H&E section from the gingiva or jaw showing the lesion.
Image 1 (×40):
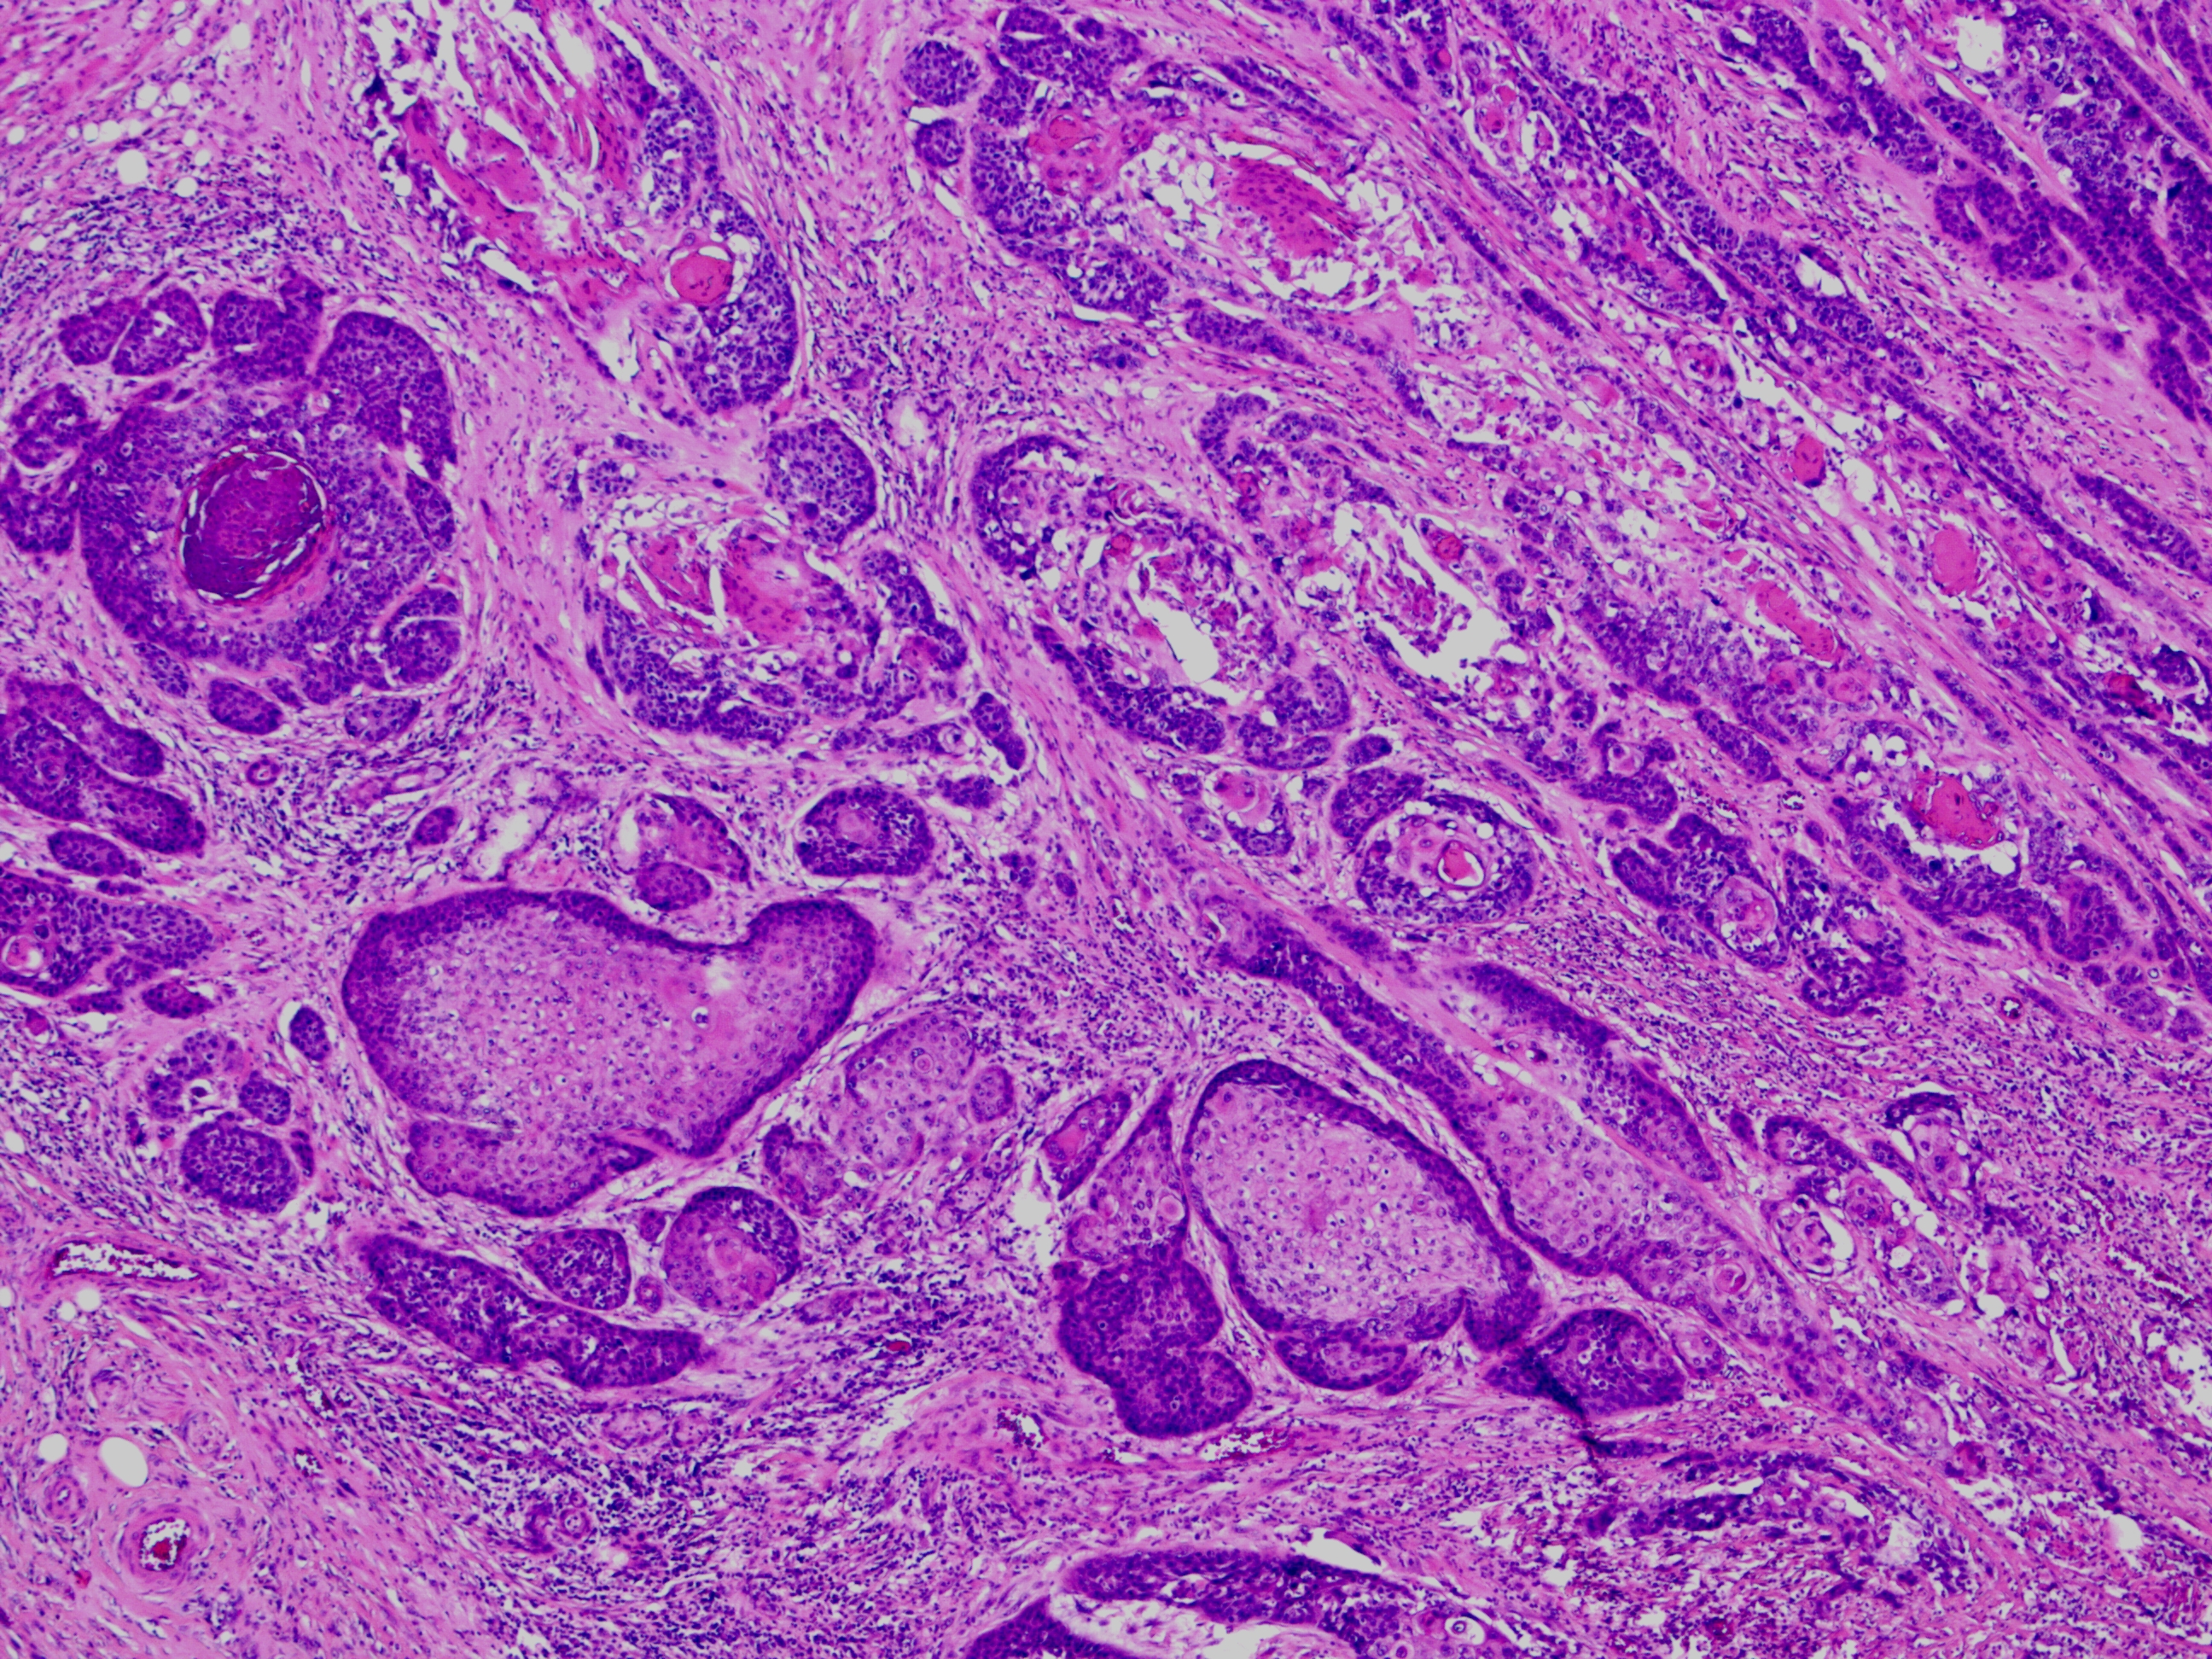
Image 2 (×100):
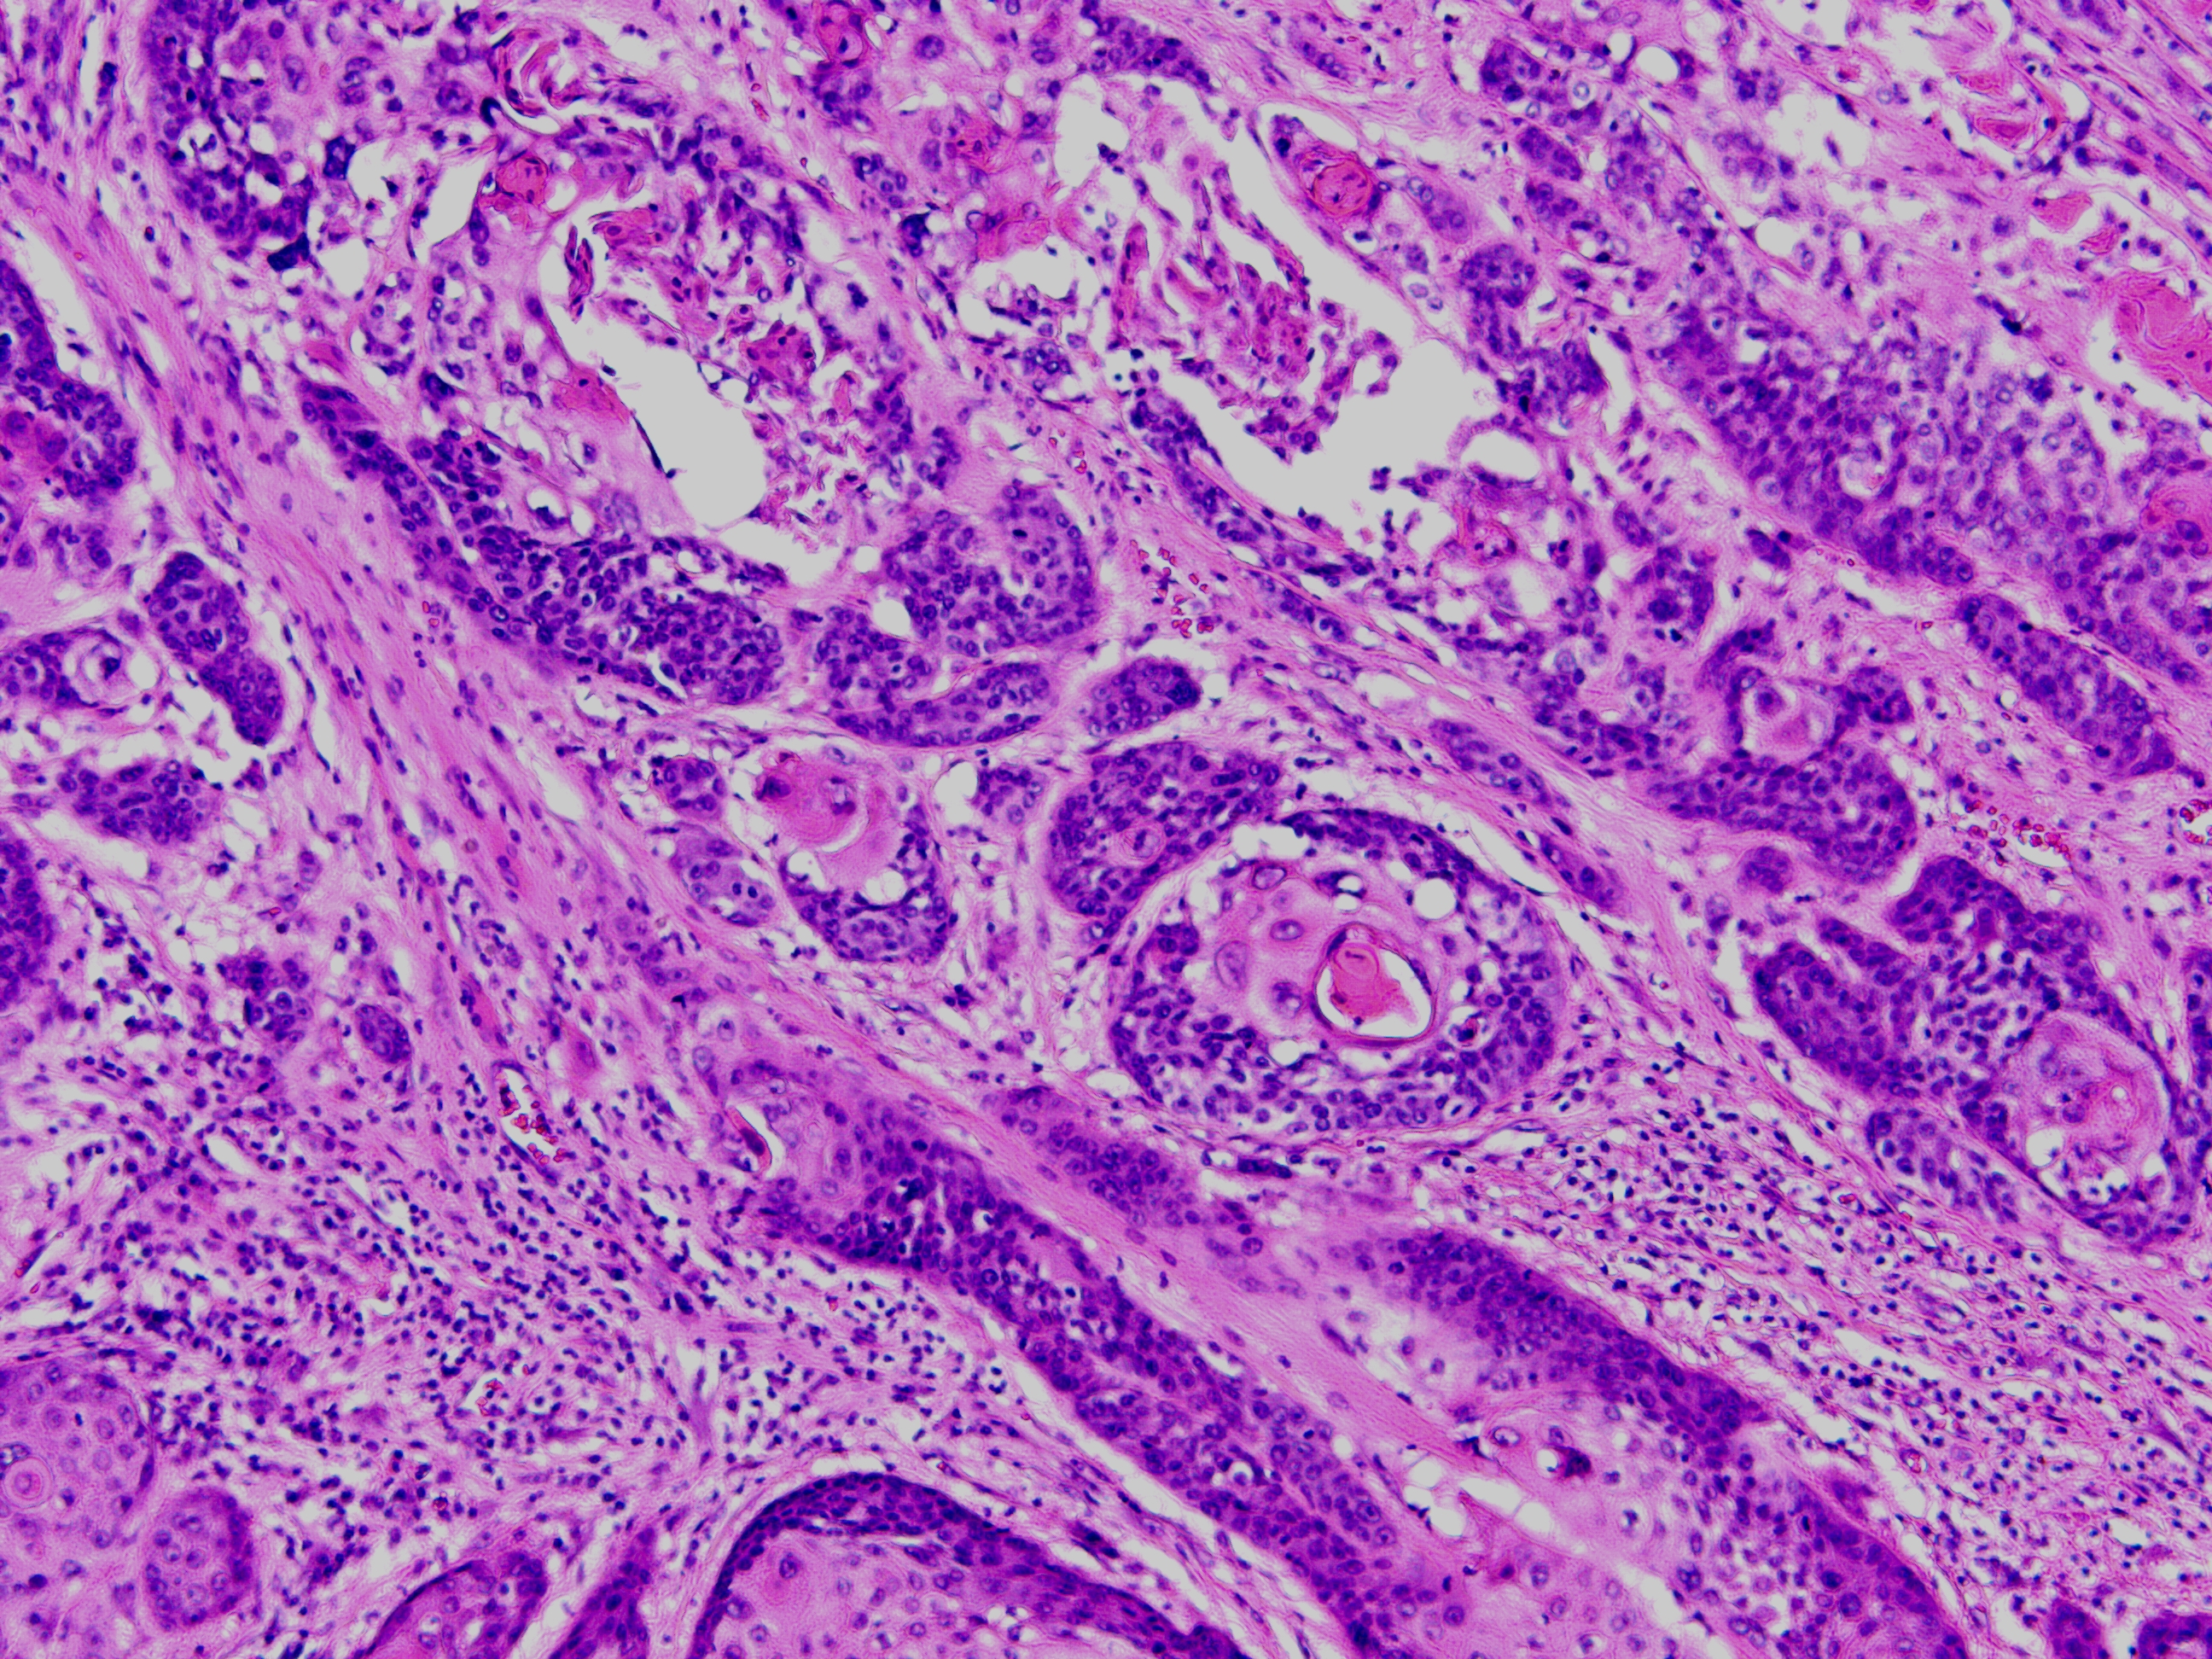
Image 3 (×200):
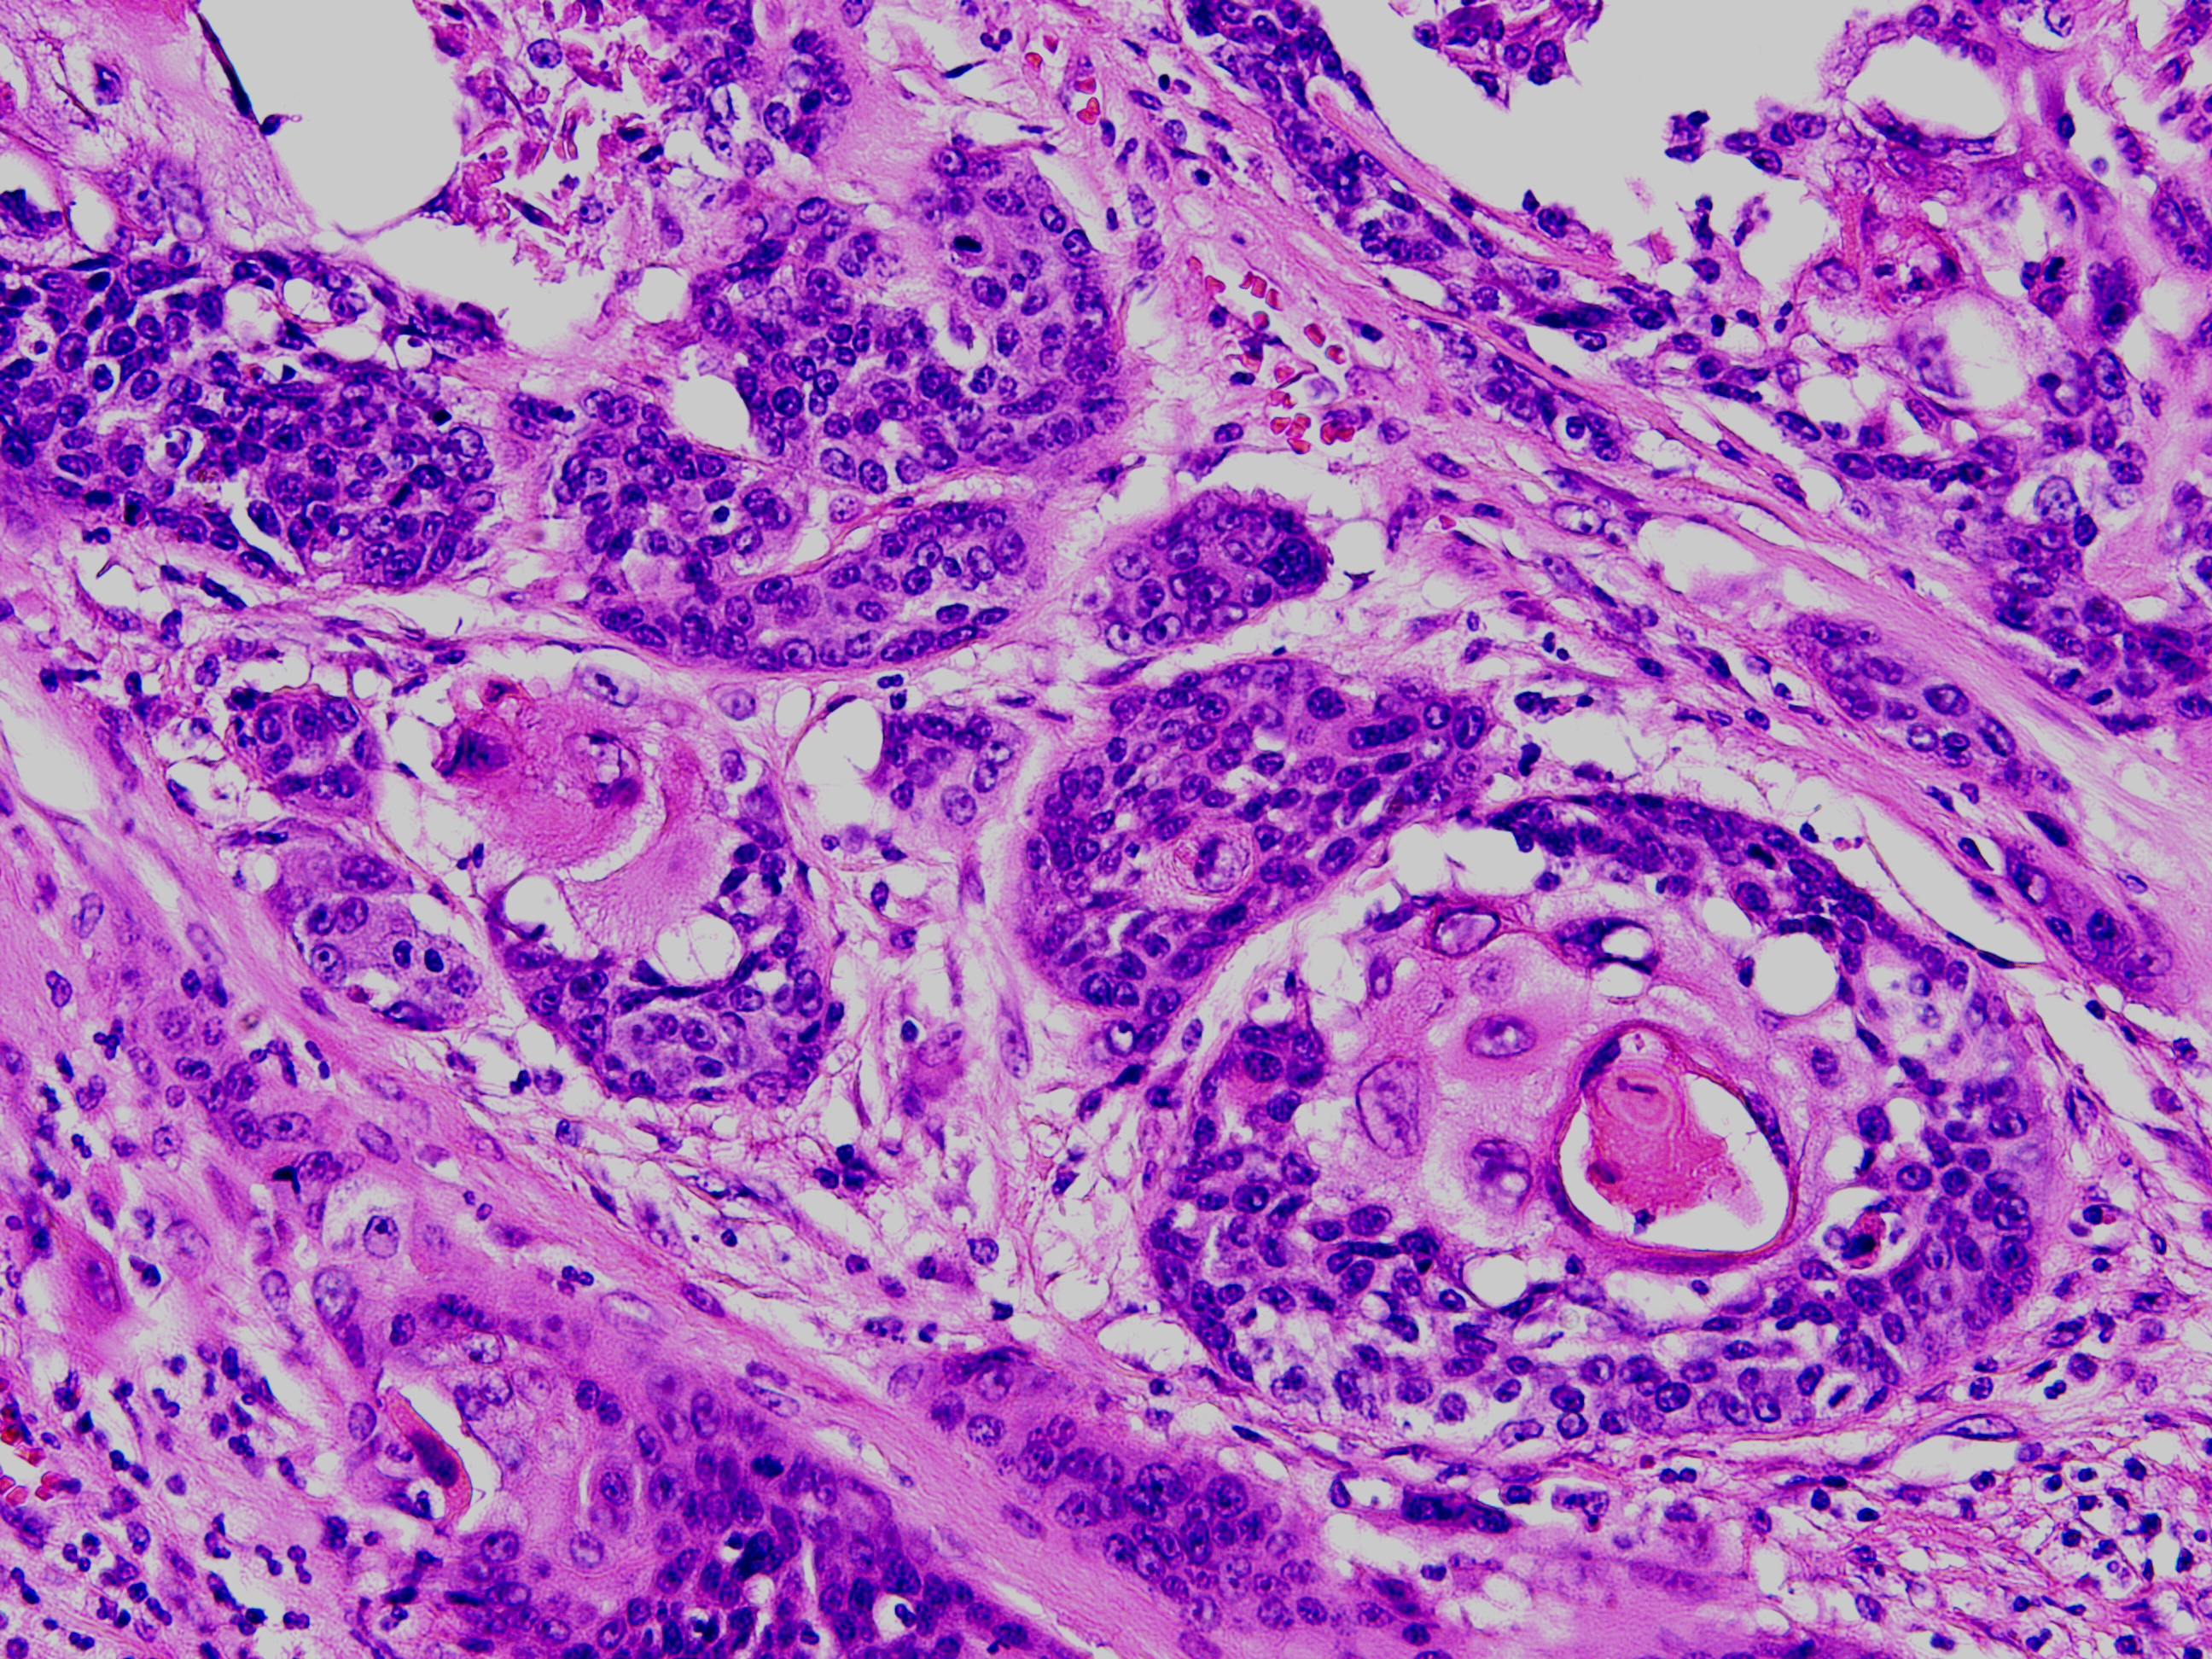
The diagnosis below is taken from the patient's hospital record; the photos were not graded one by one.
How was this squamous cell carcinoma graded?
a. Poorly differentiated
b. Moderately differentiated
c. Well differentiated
Moderately differentiated (option b).